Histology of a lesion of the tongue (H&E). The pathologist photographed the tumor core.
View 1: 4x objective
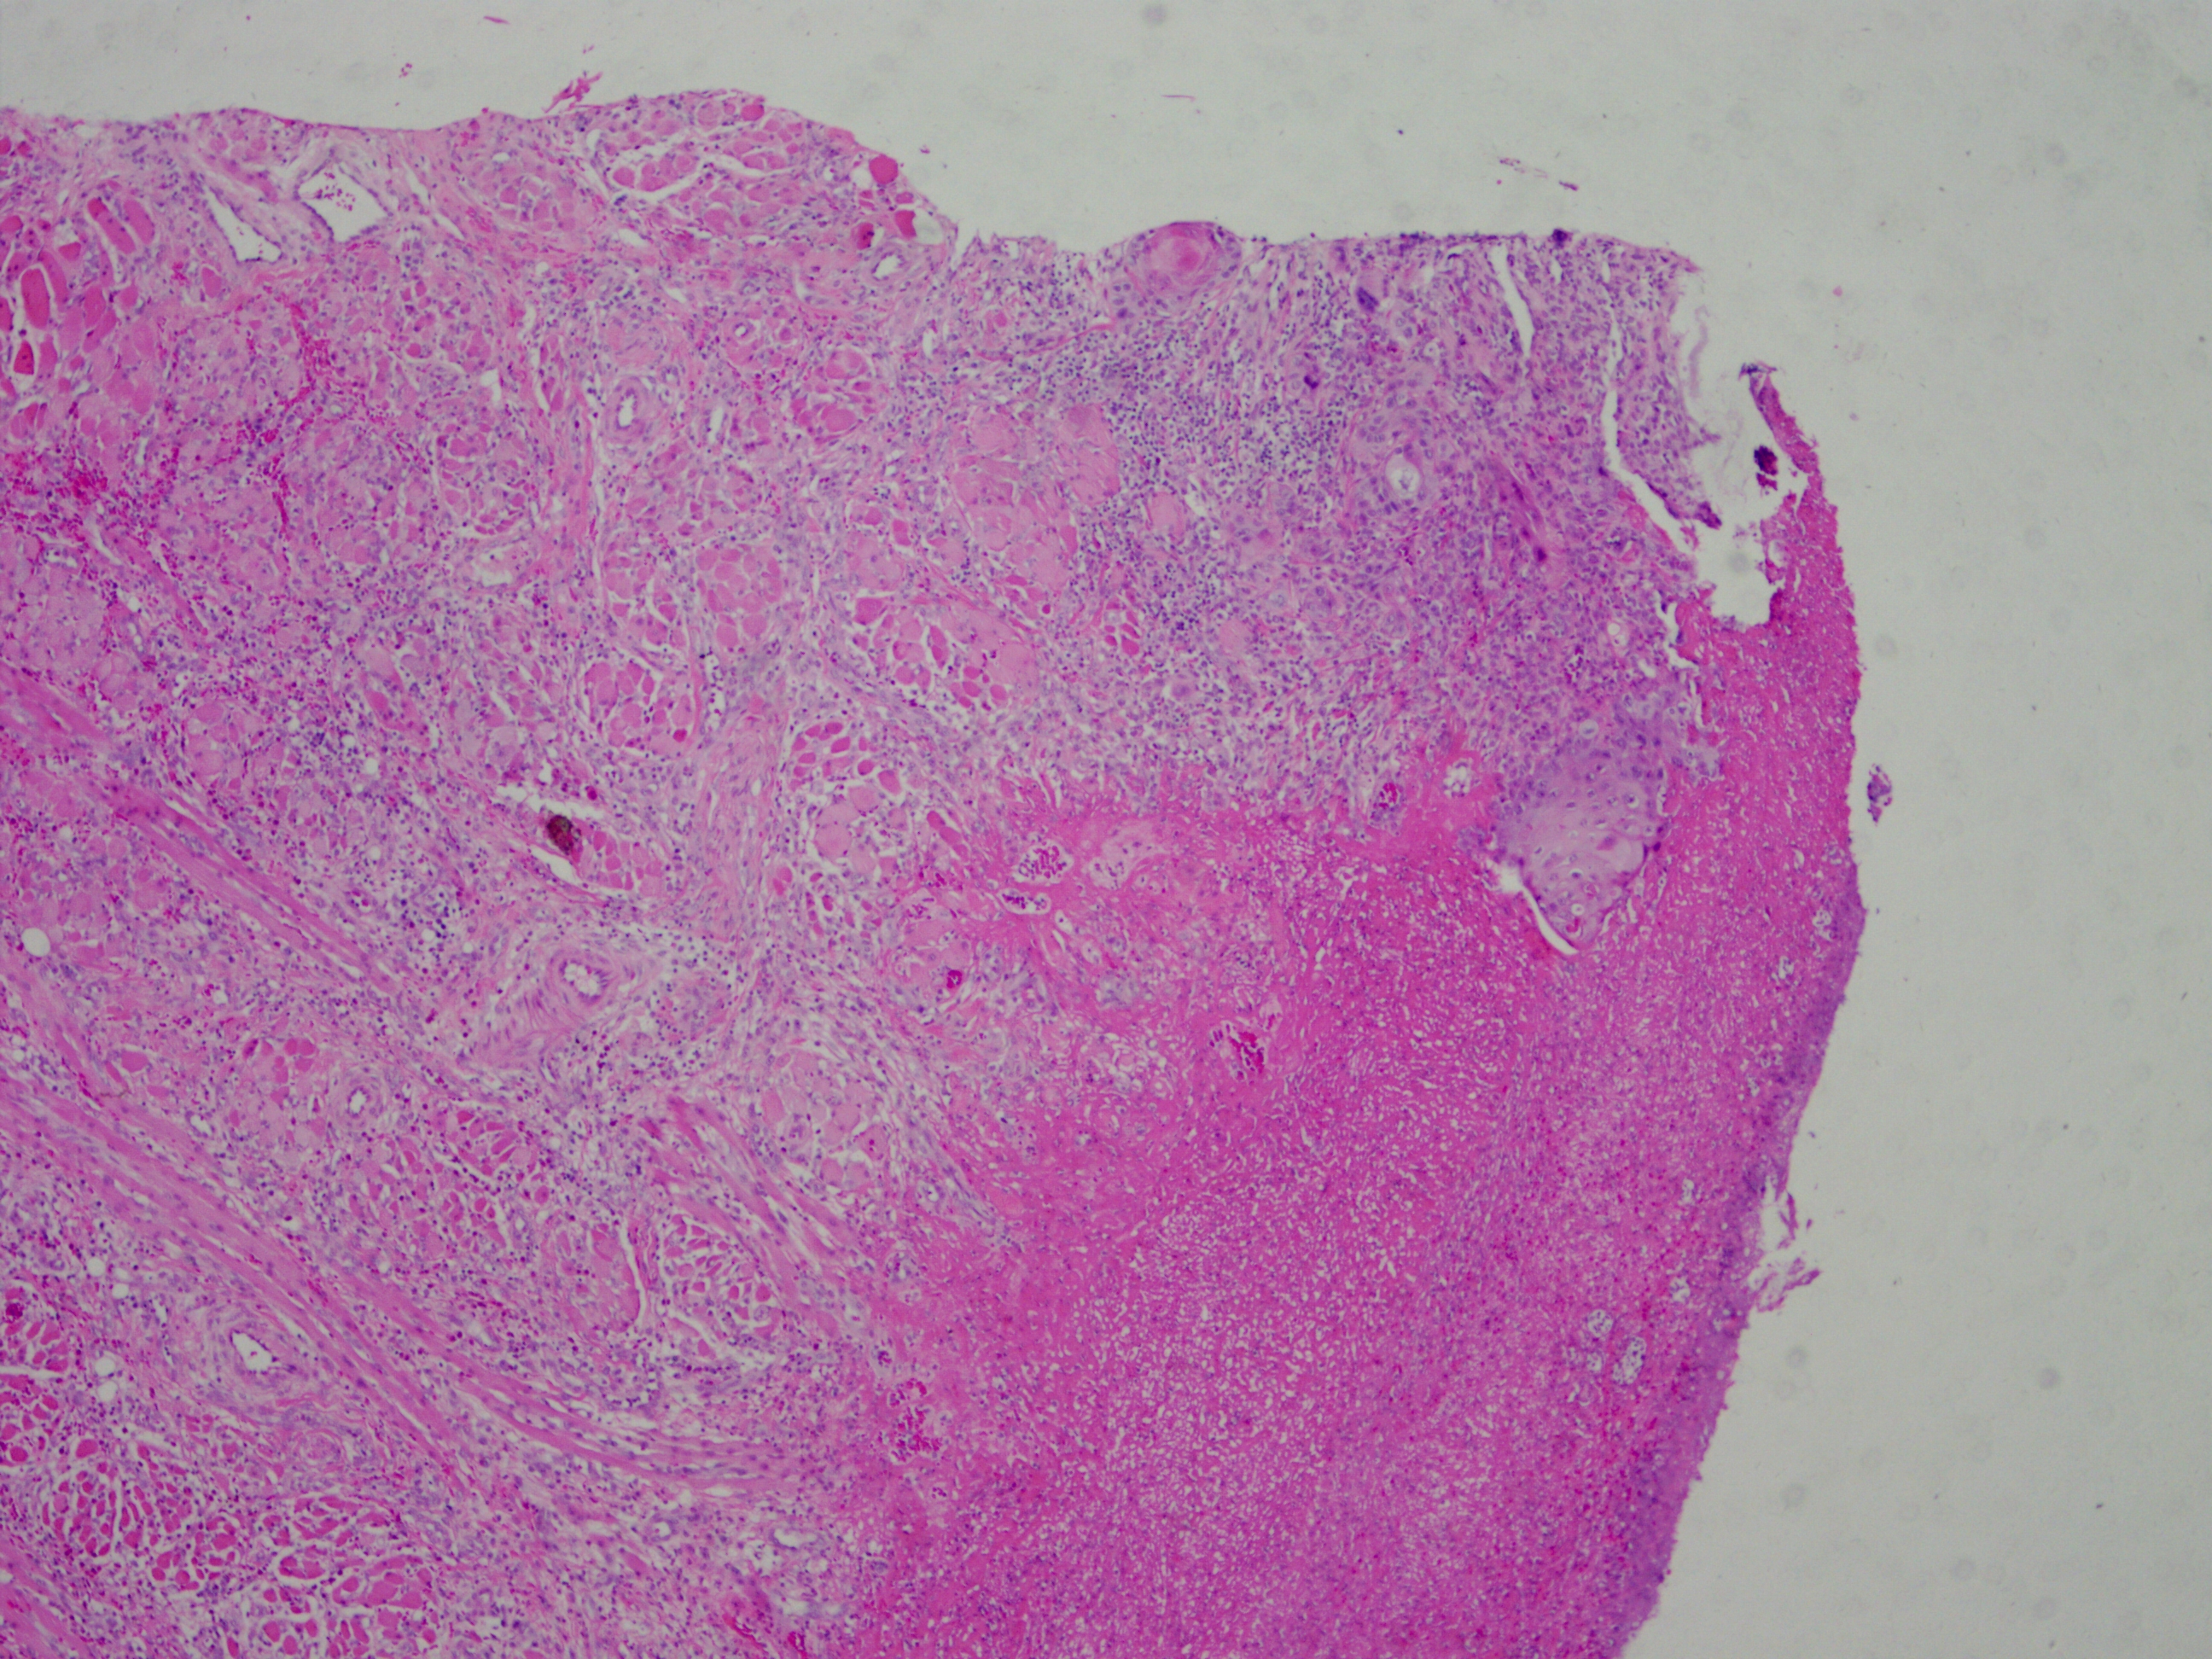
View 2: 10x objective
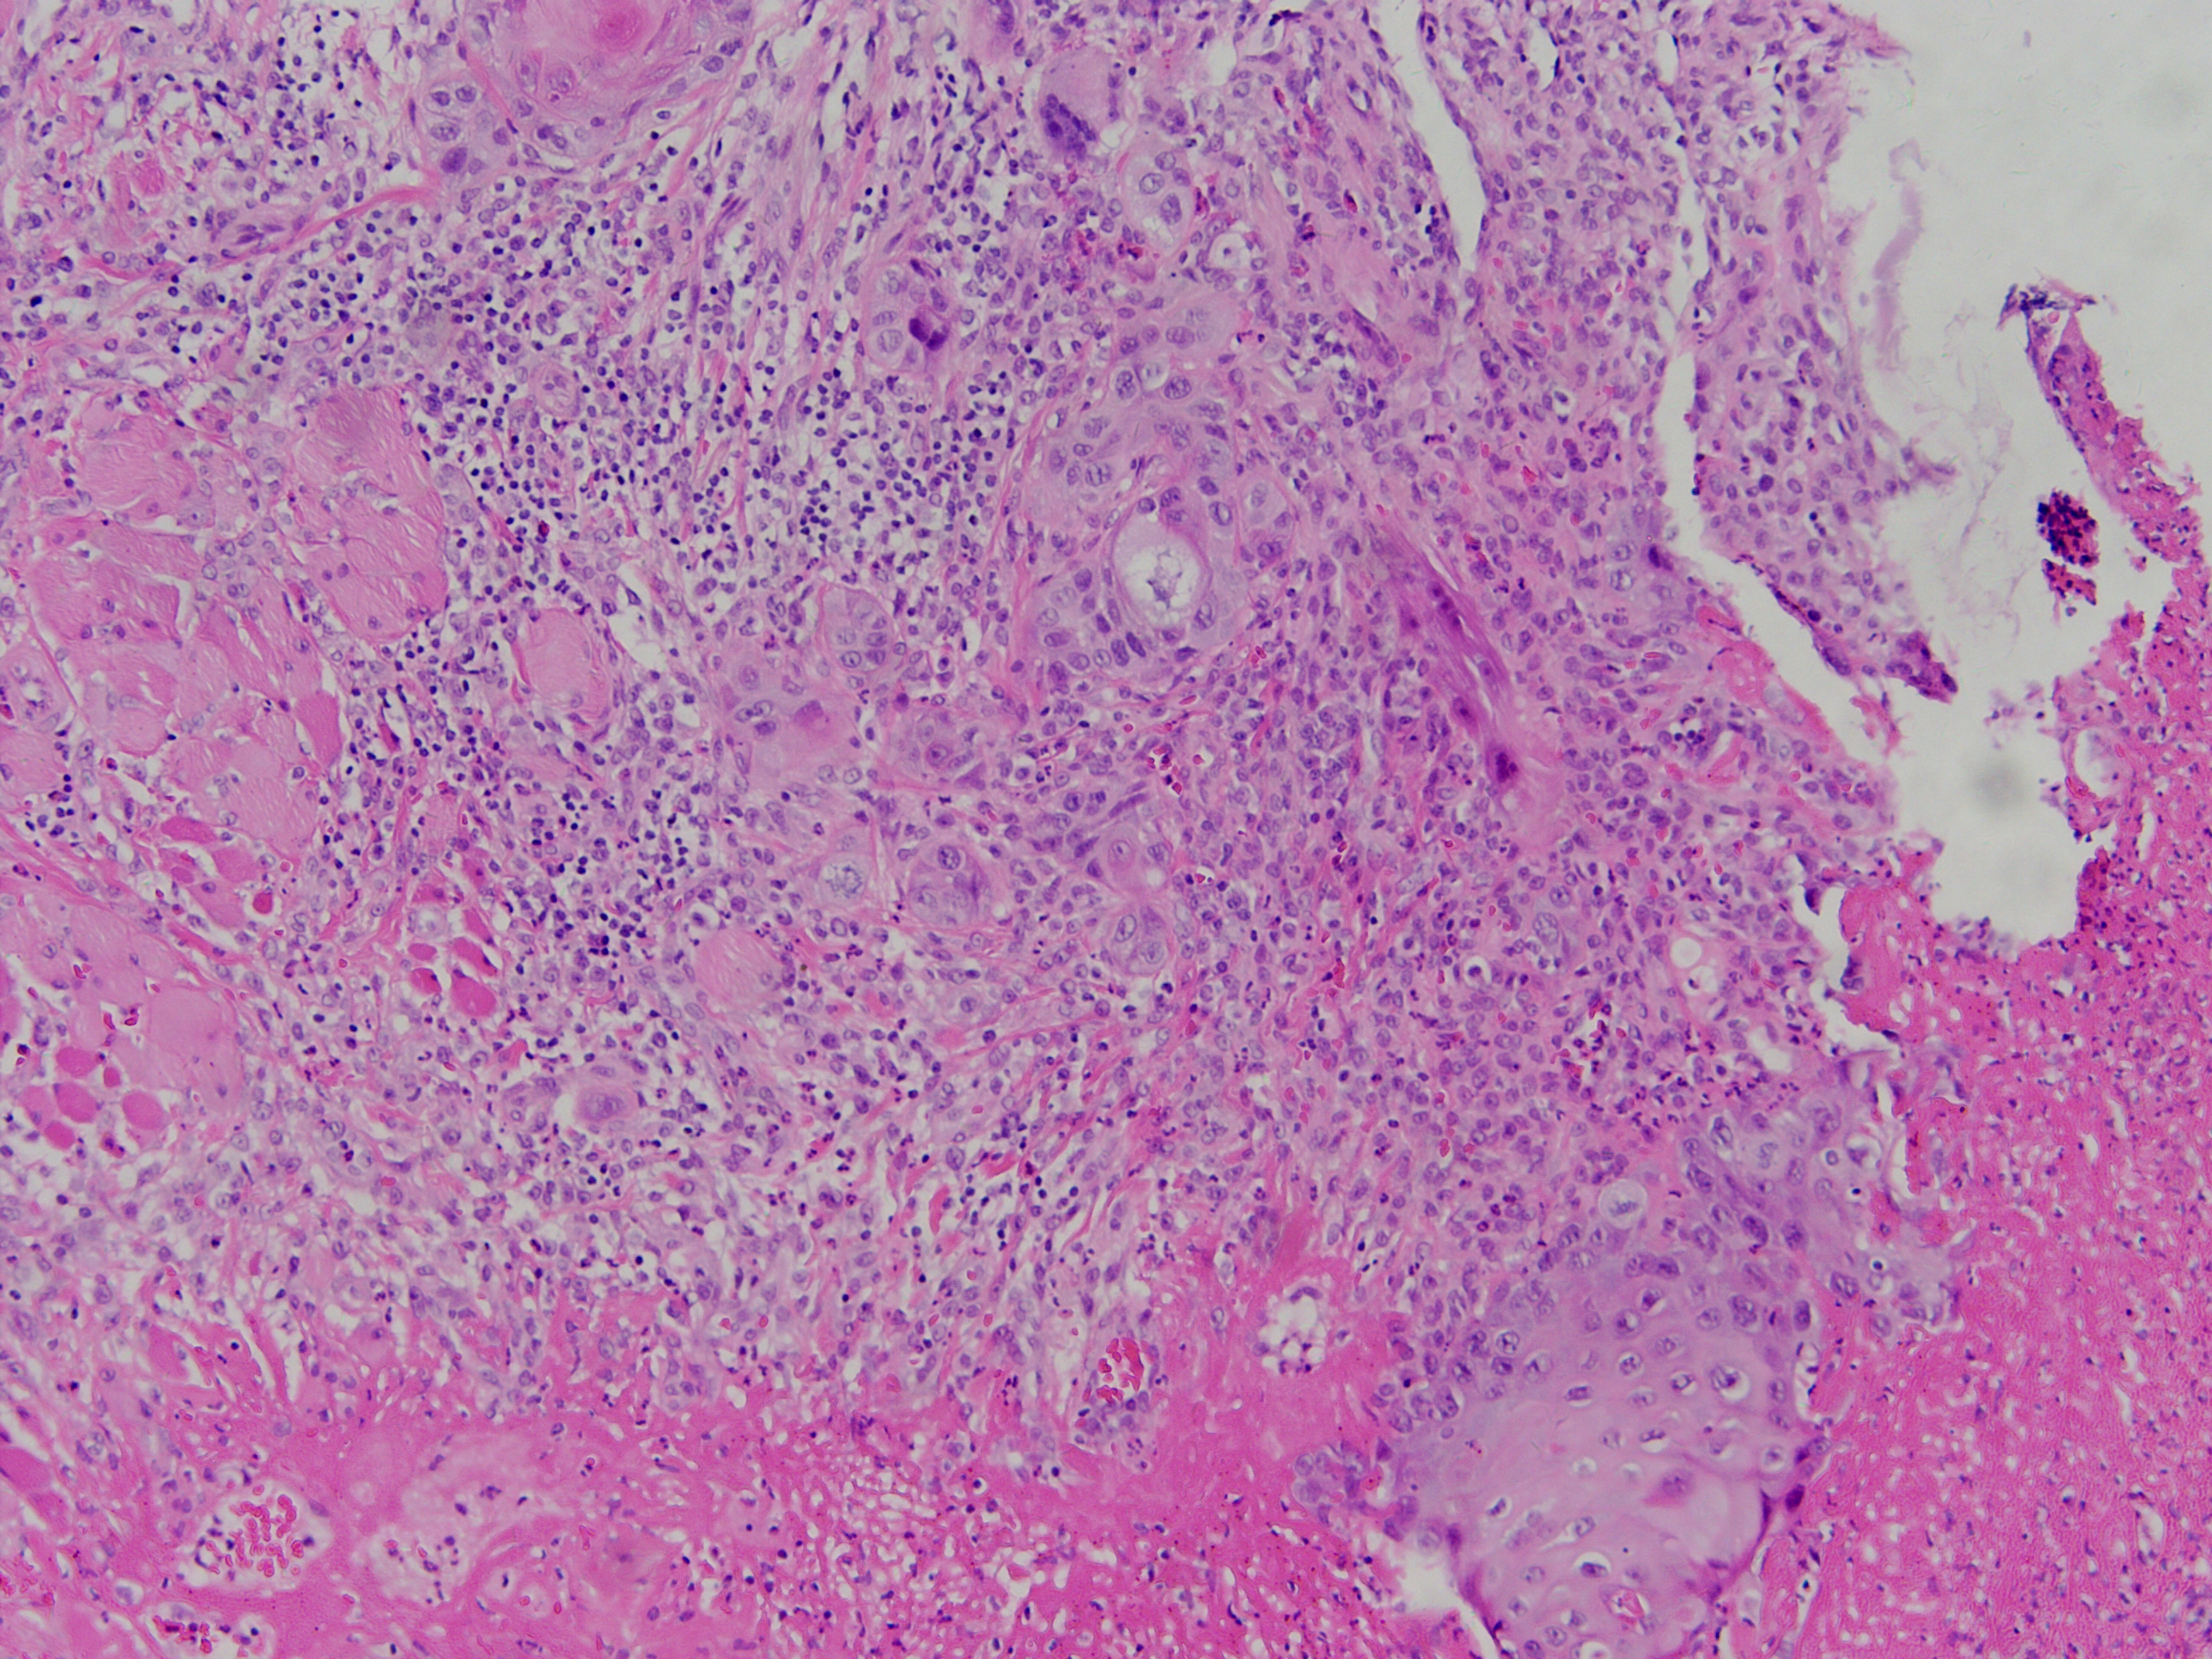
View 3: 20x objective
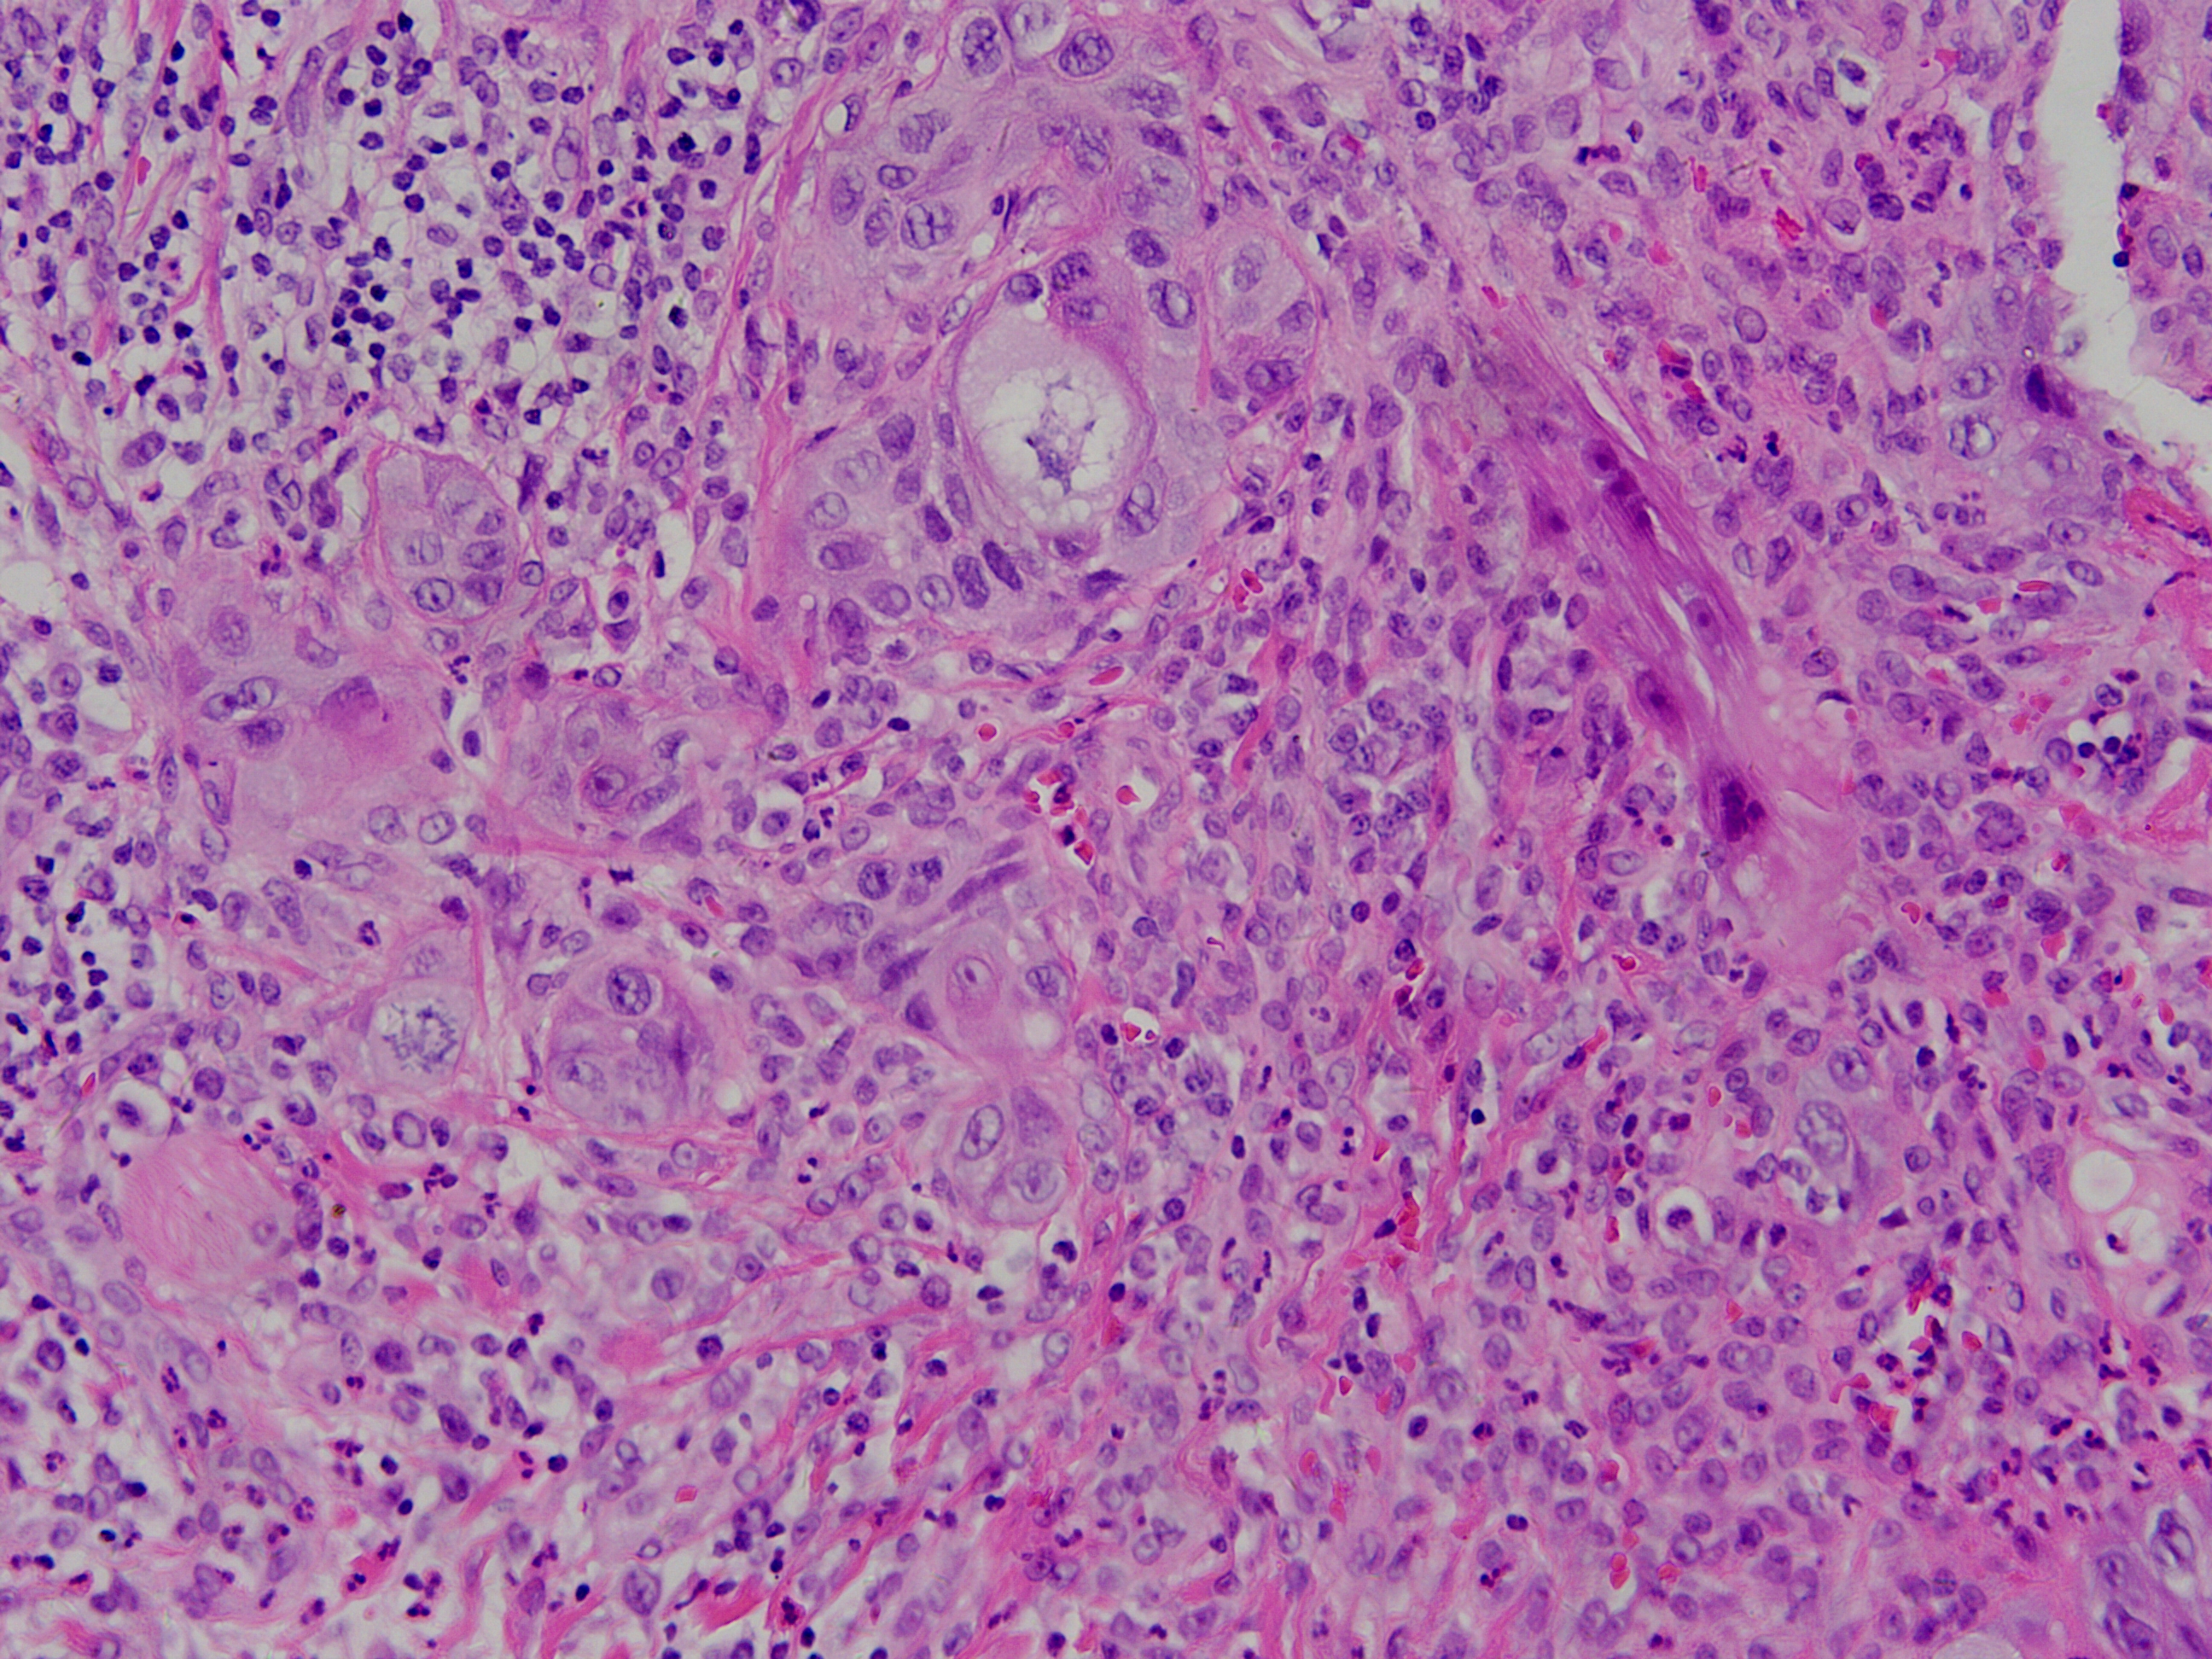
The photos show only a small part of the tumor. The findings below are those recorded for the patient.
{"diagnosis": "squamous cell carcinoma", "differentiation": "moderately differentiated", "recorded_in_chart": {"vascular_invasion": false, "perineural_invasion": false, "lymph_node_metastasis": false, "surgical_margin": "clear of tumor"}}